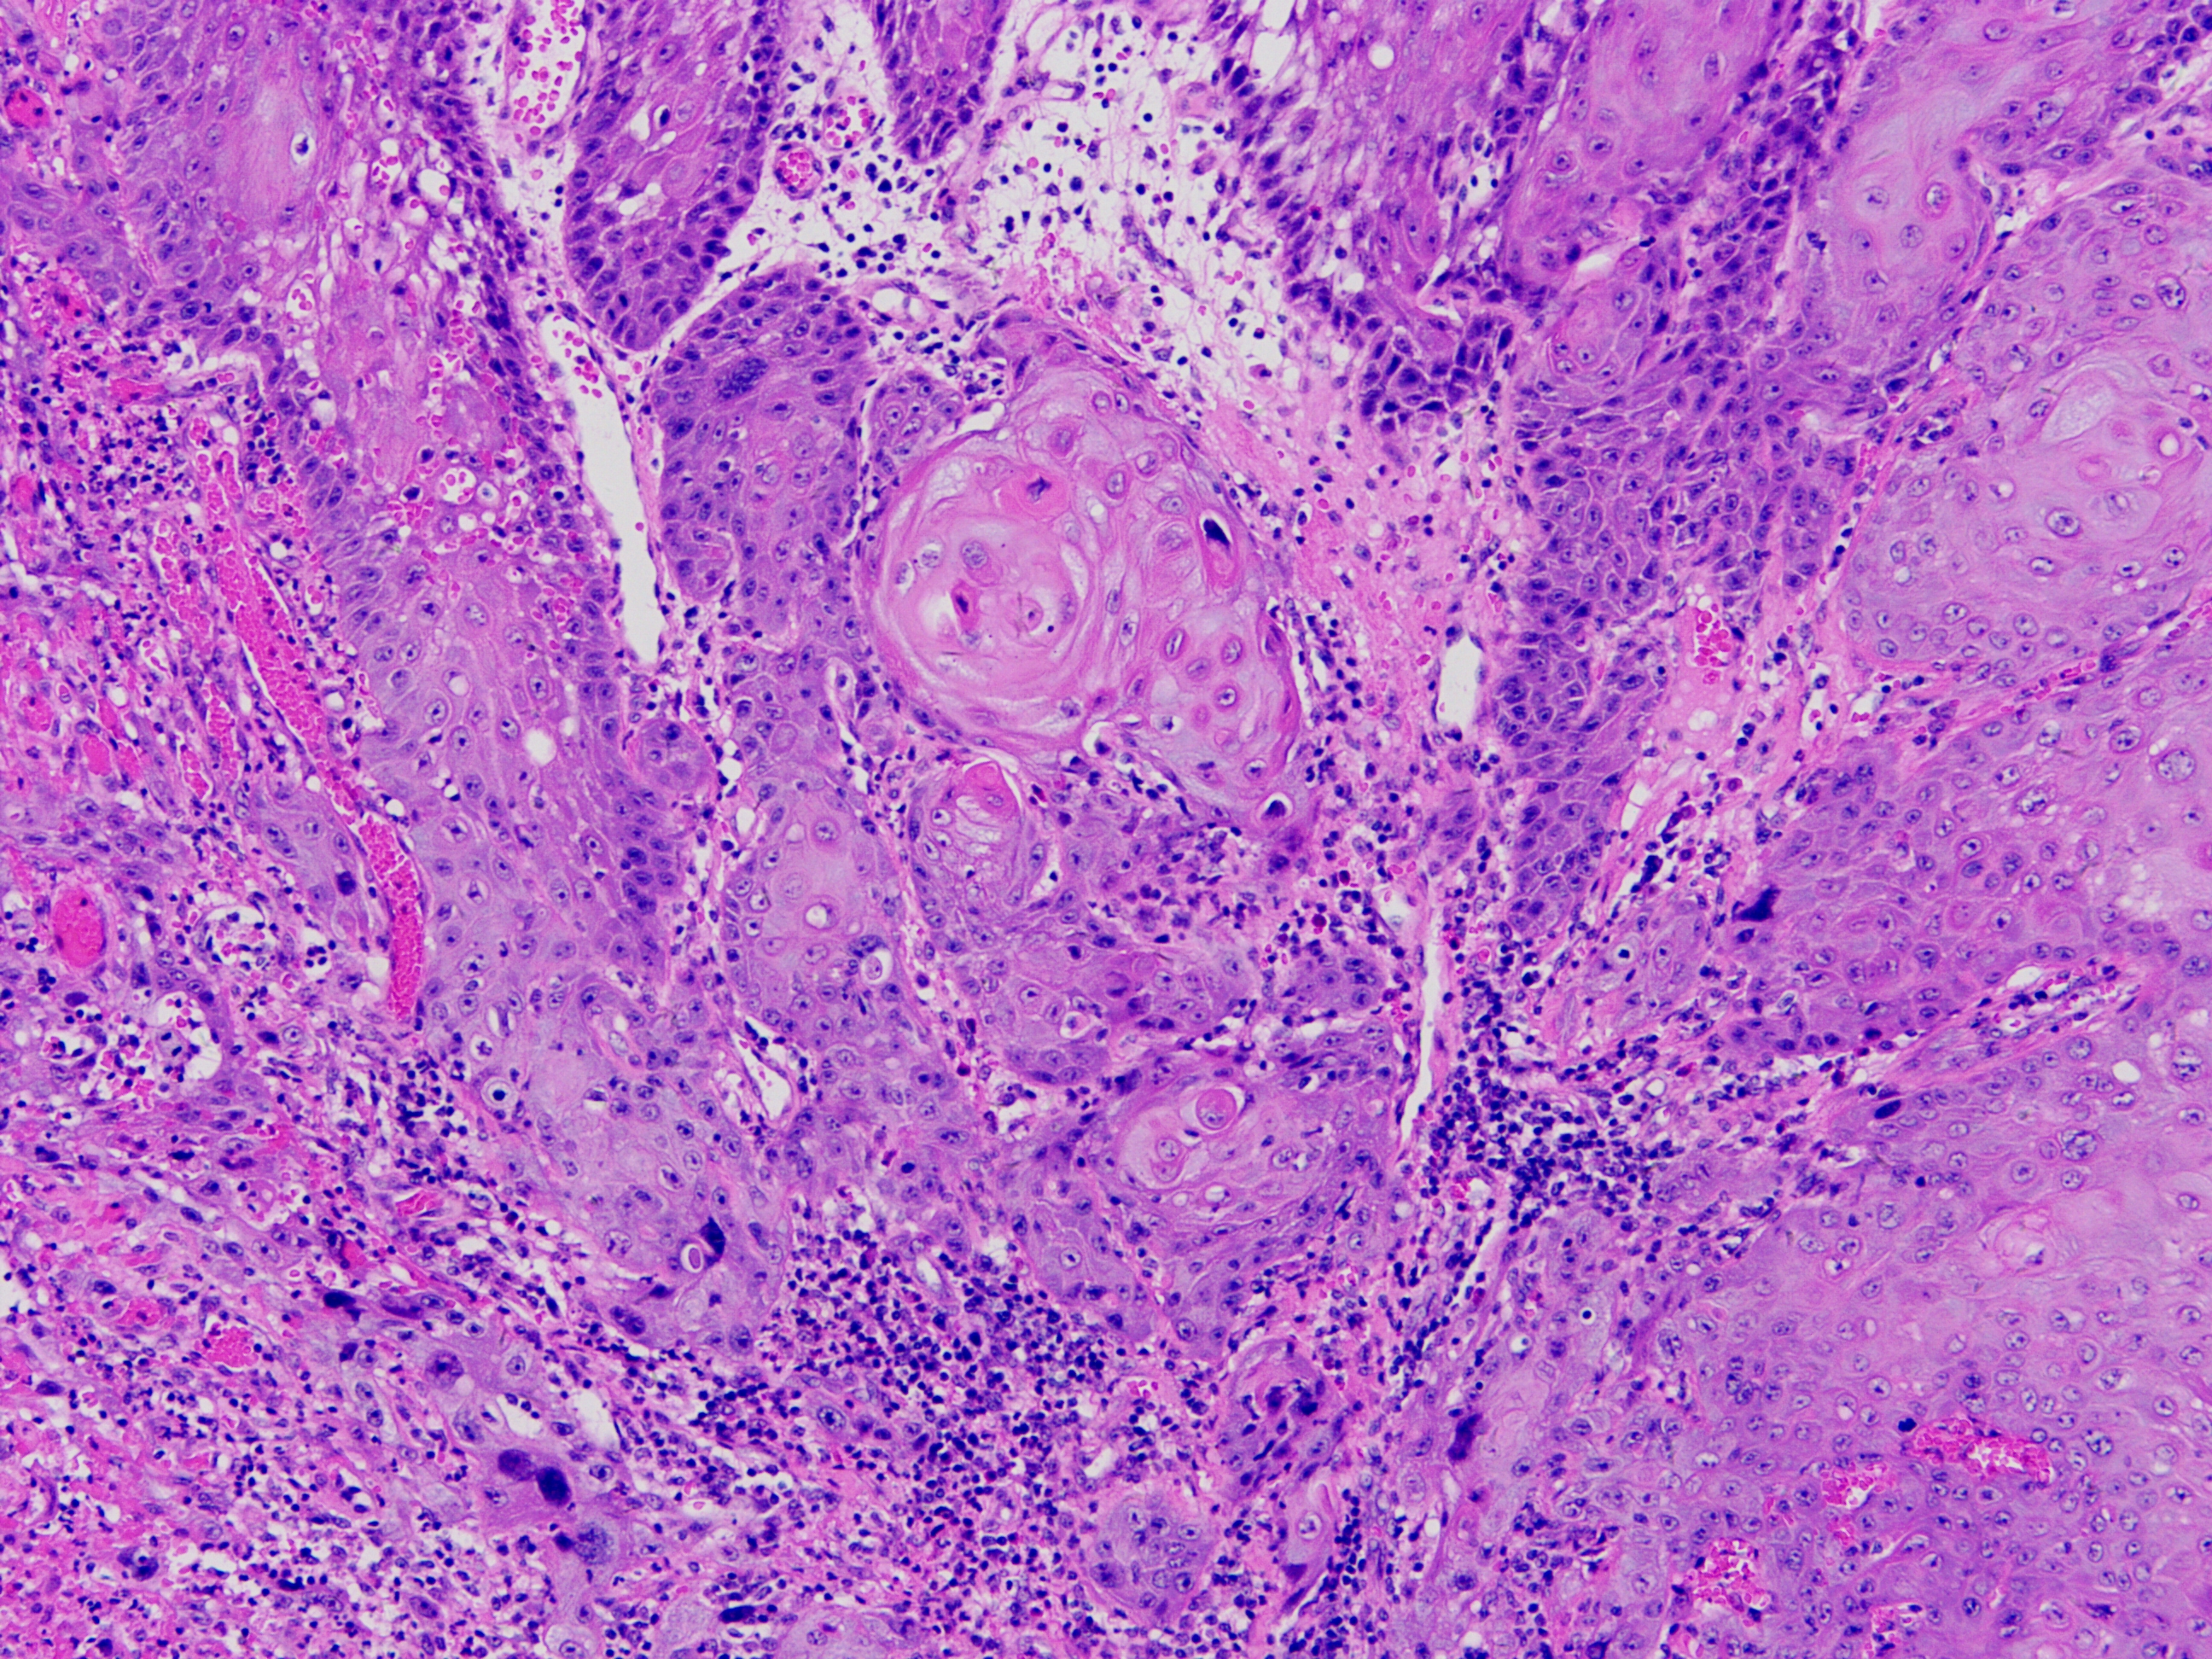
Above: original magnification x100.
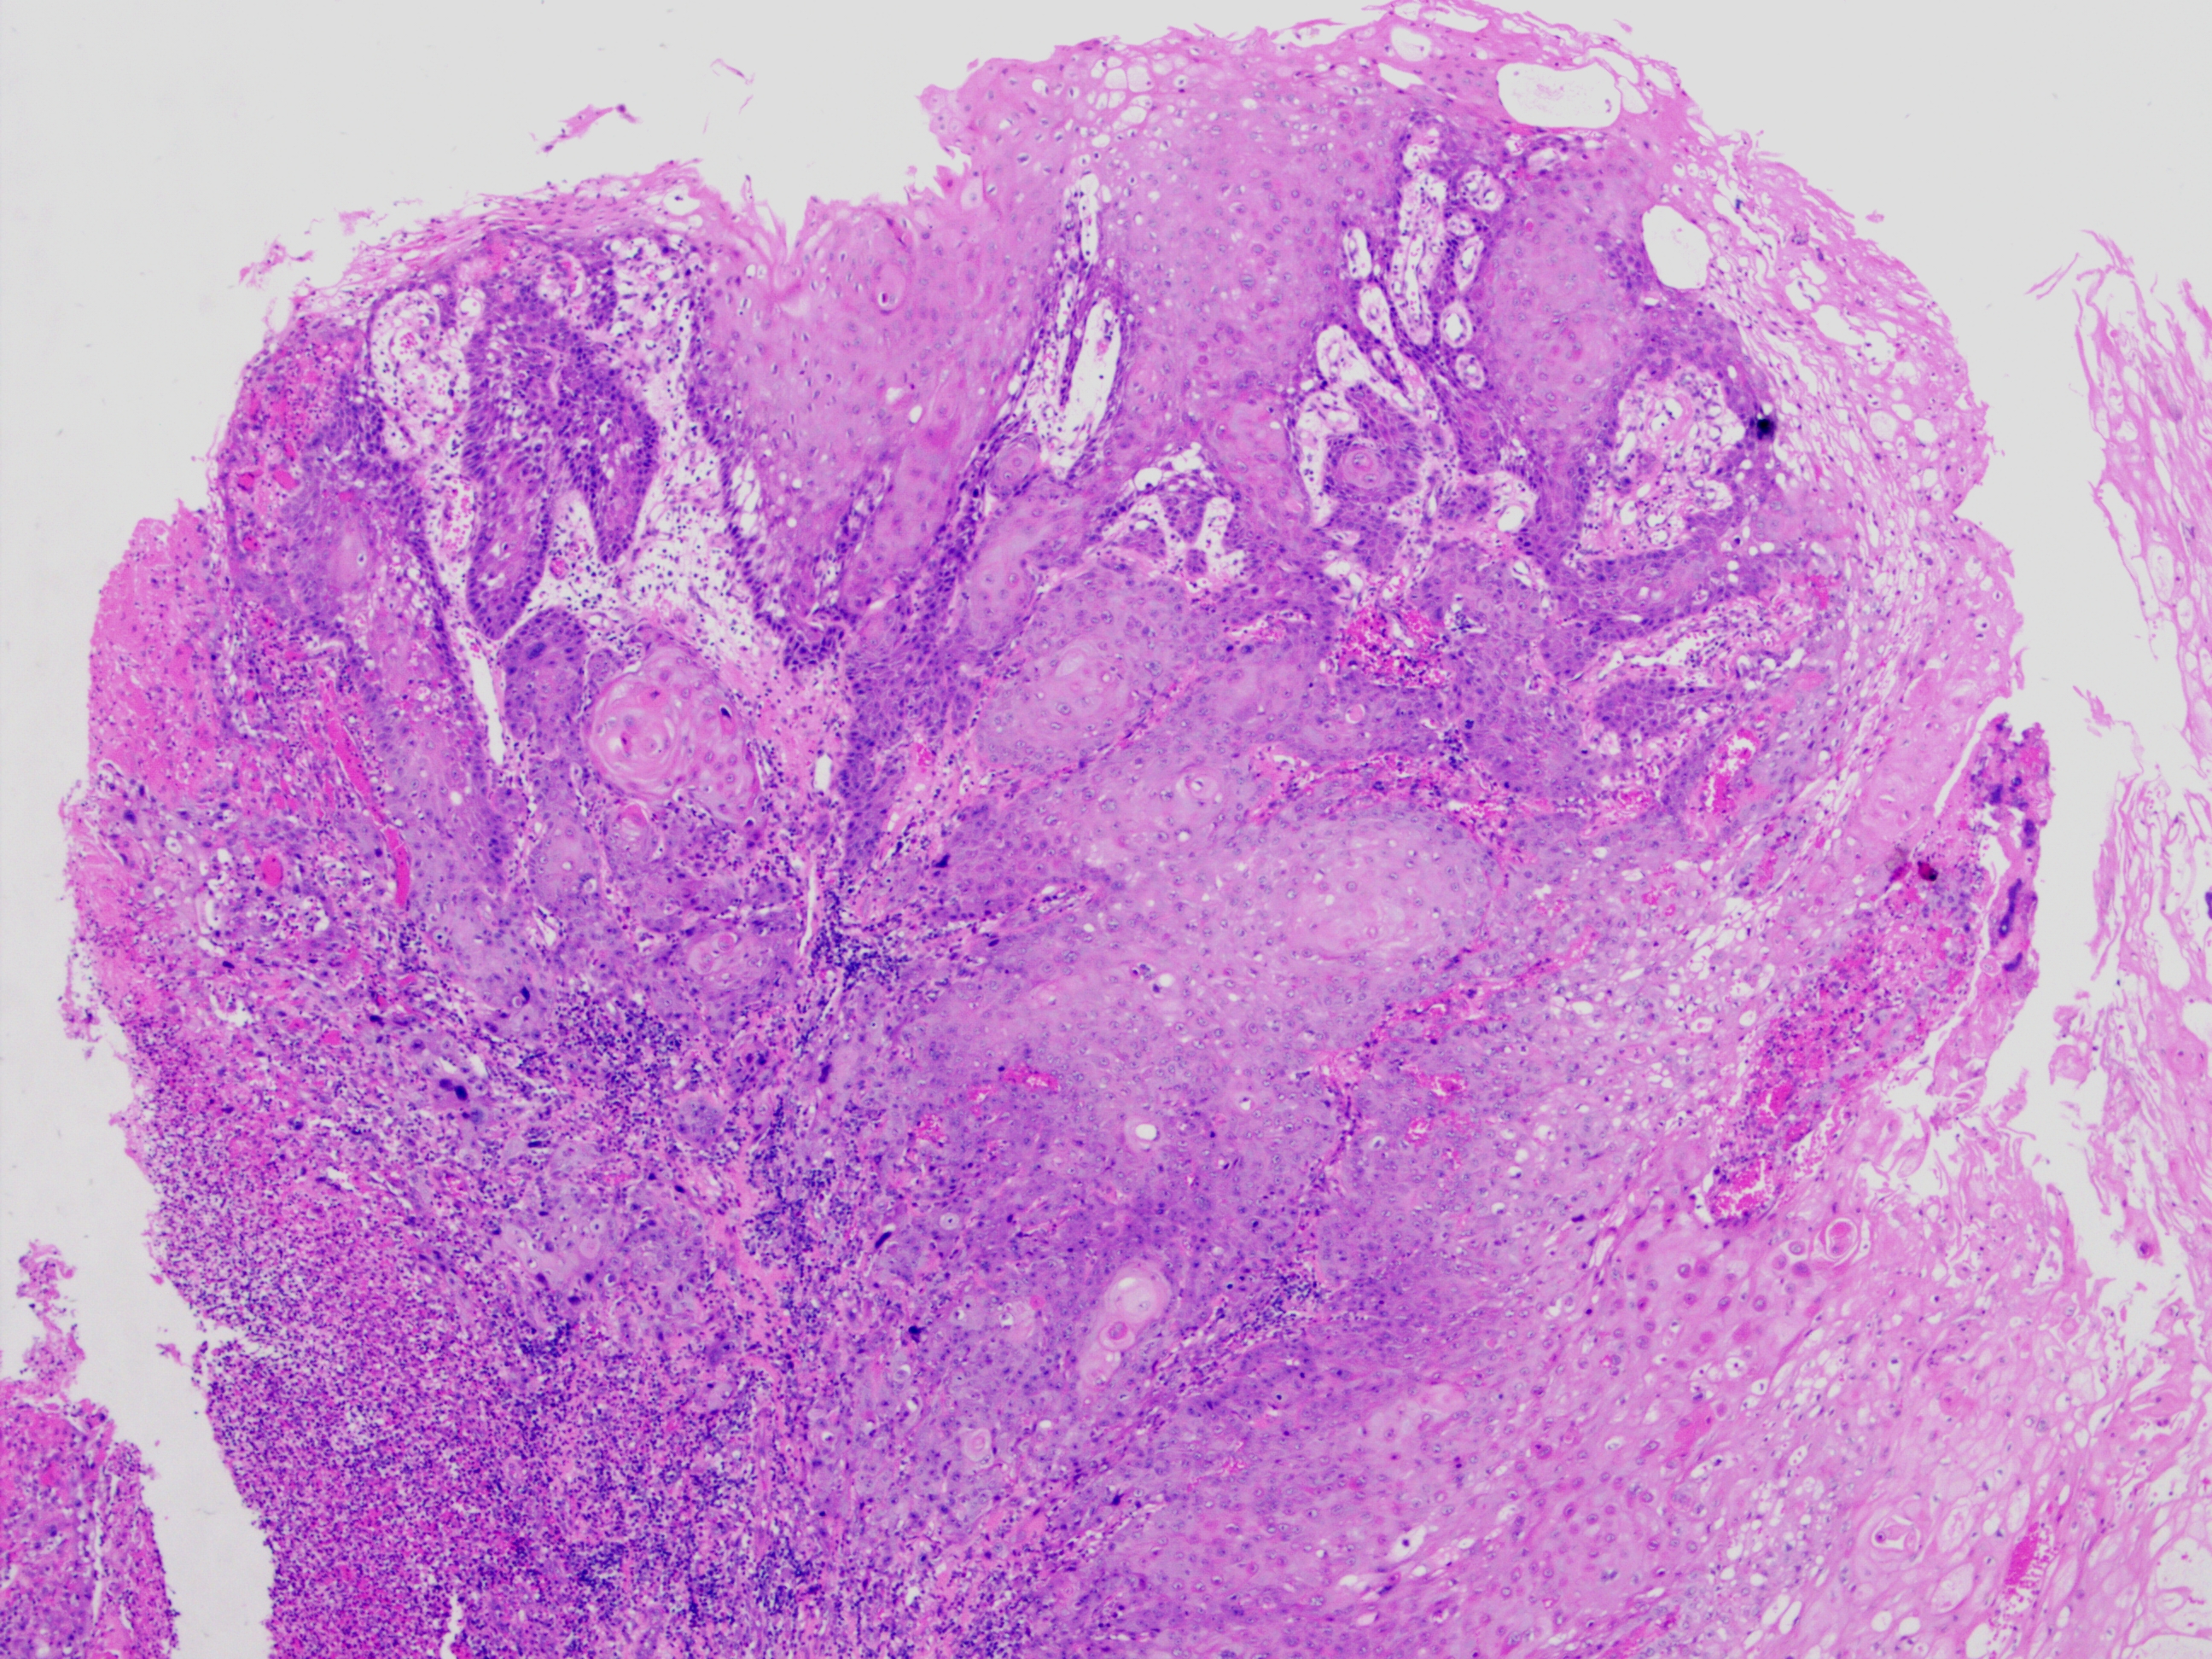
Above: original magnification x40.
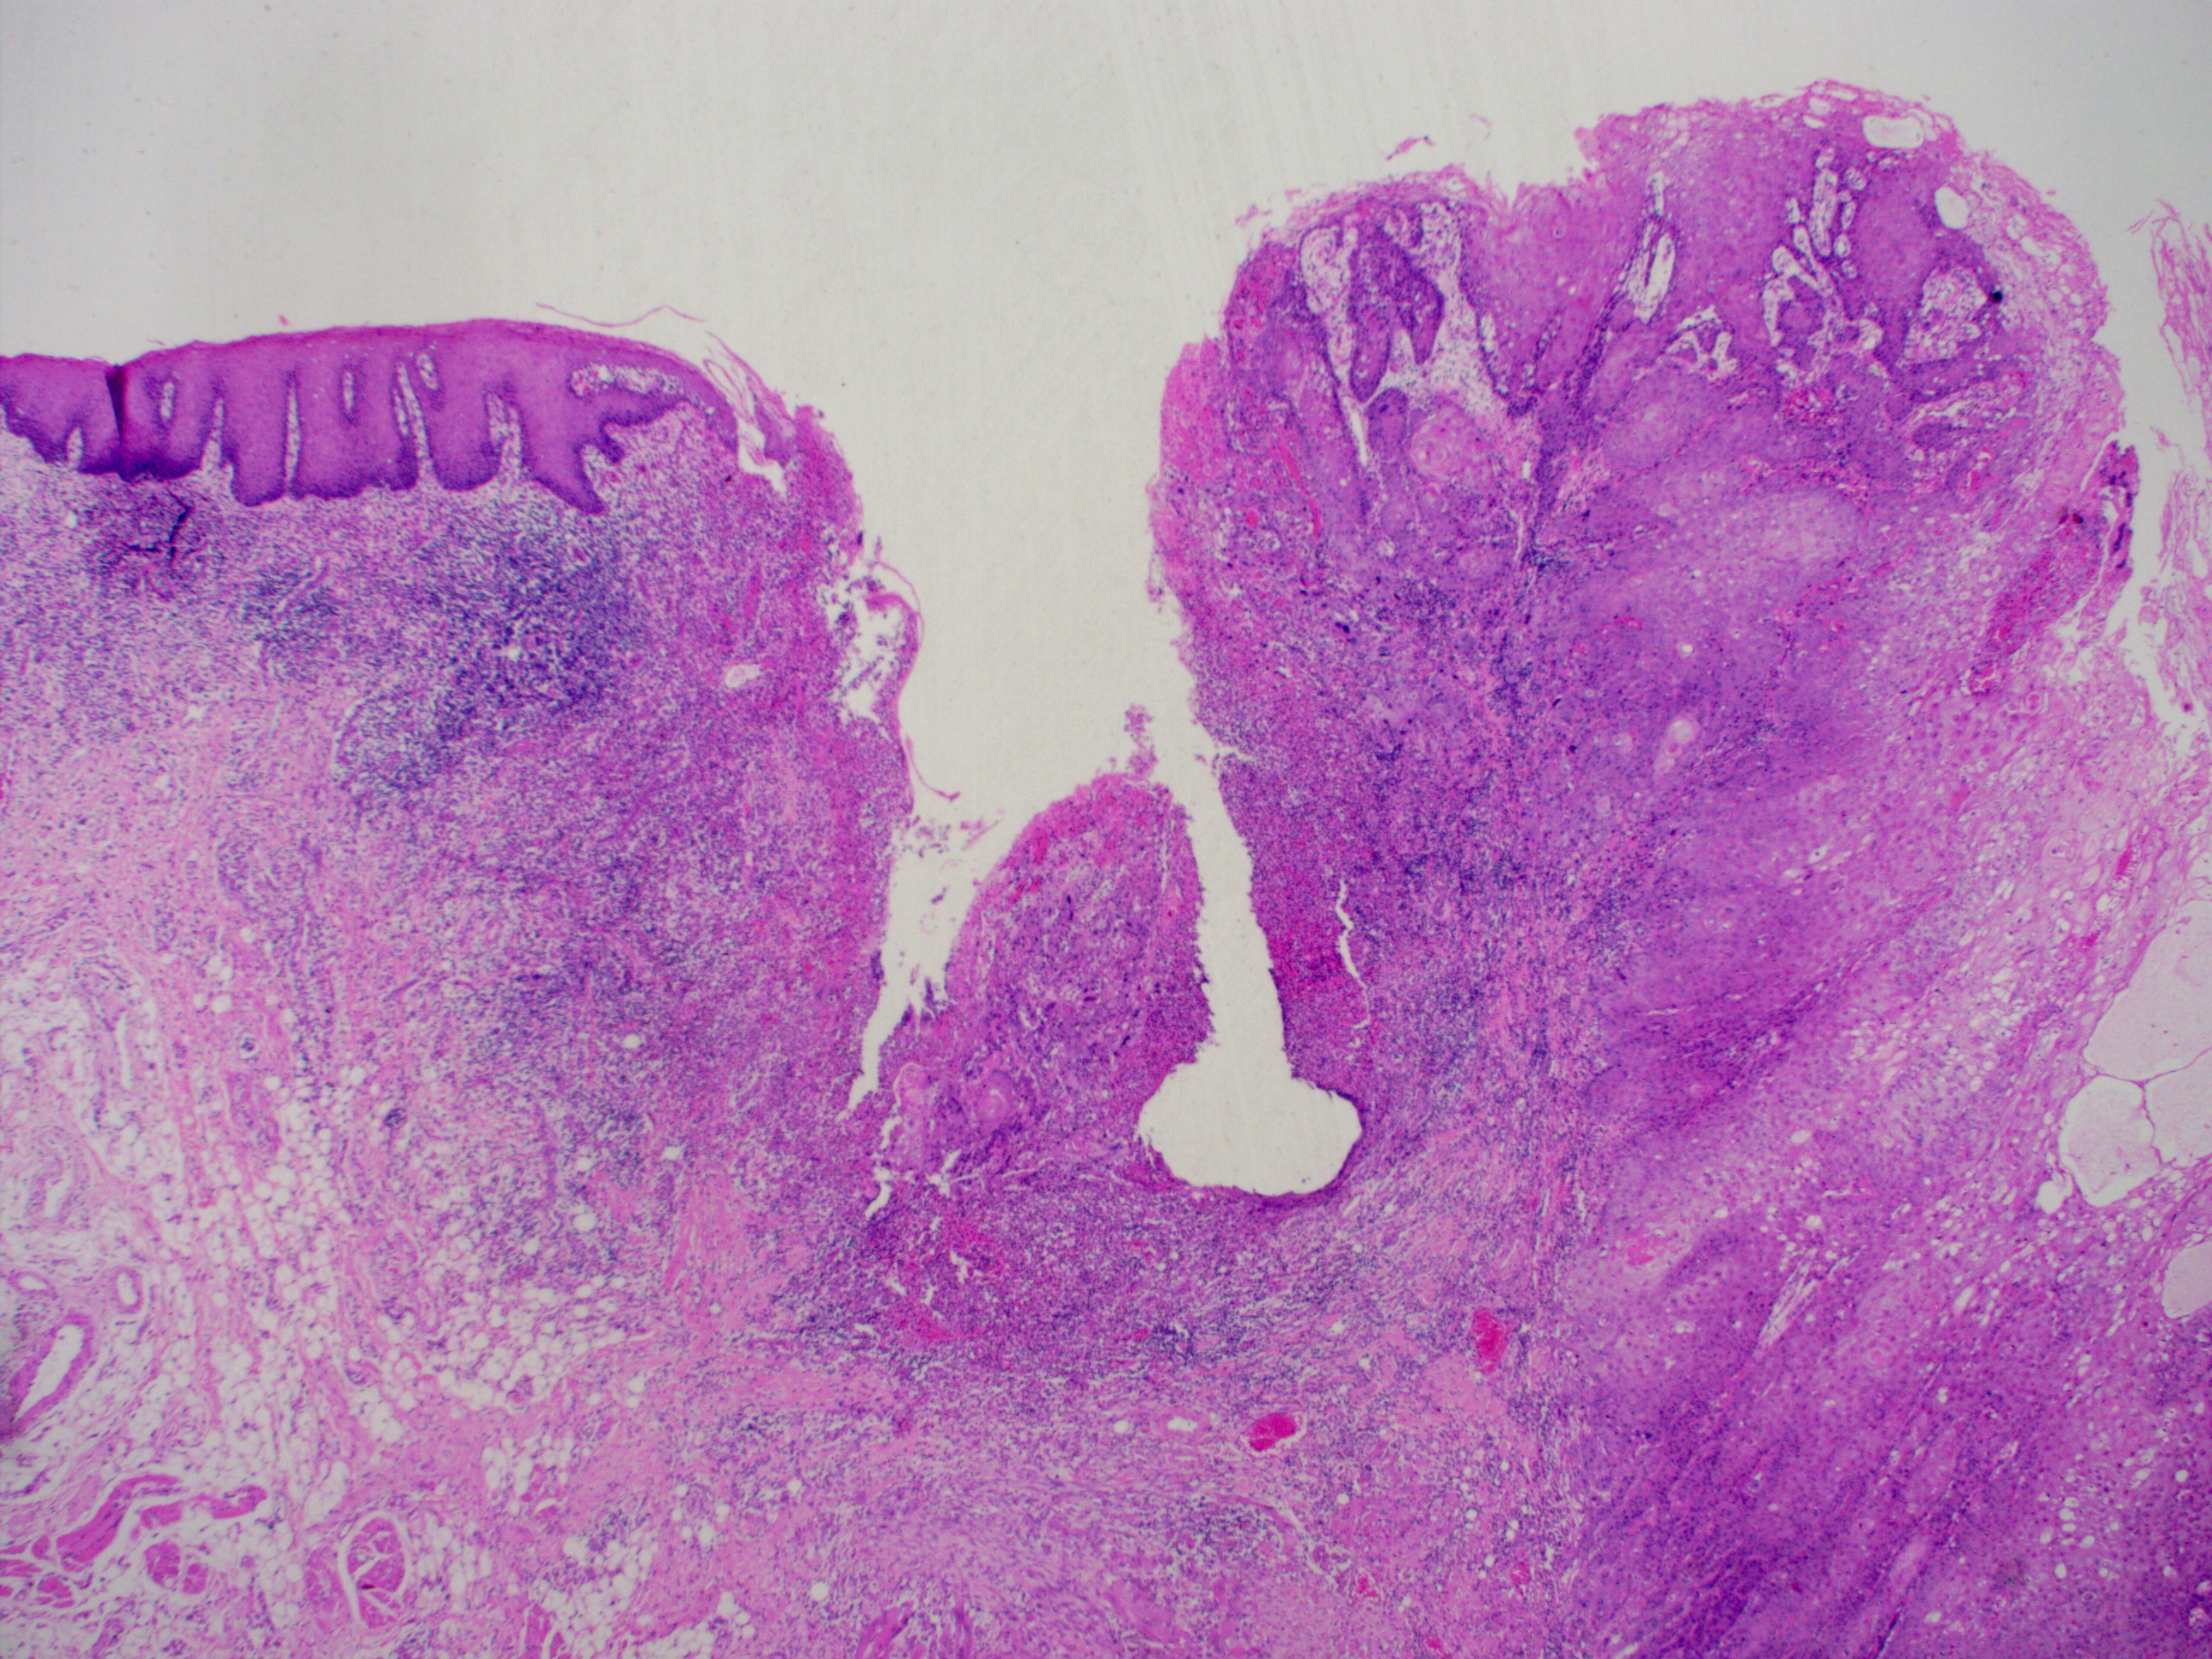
Above: original magnification x20.
Paraffin section from the inner cheek, H&E: three views of one area from the lesion.
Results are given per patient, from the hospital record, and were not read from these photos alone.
Diagnosis: oral squamous cell carcinoma
Tumor differentiation: well differentiated
Vascular invasion: not recorded
Perineural invasion (PNI): not recorded
Regional lymph node metastasis: not recorded
Resection margin: negative